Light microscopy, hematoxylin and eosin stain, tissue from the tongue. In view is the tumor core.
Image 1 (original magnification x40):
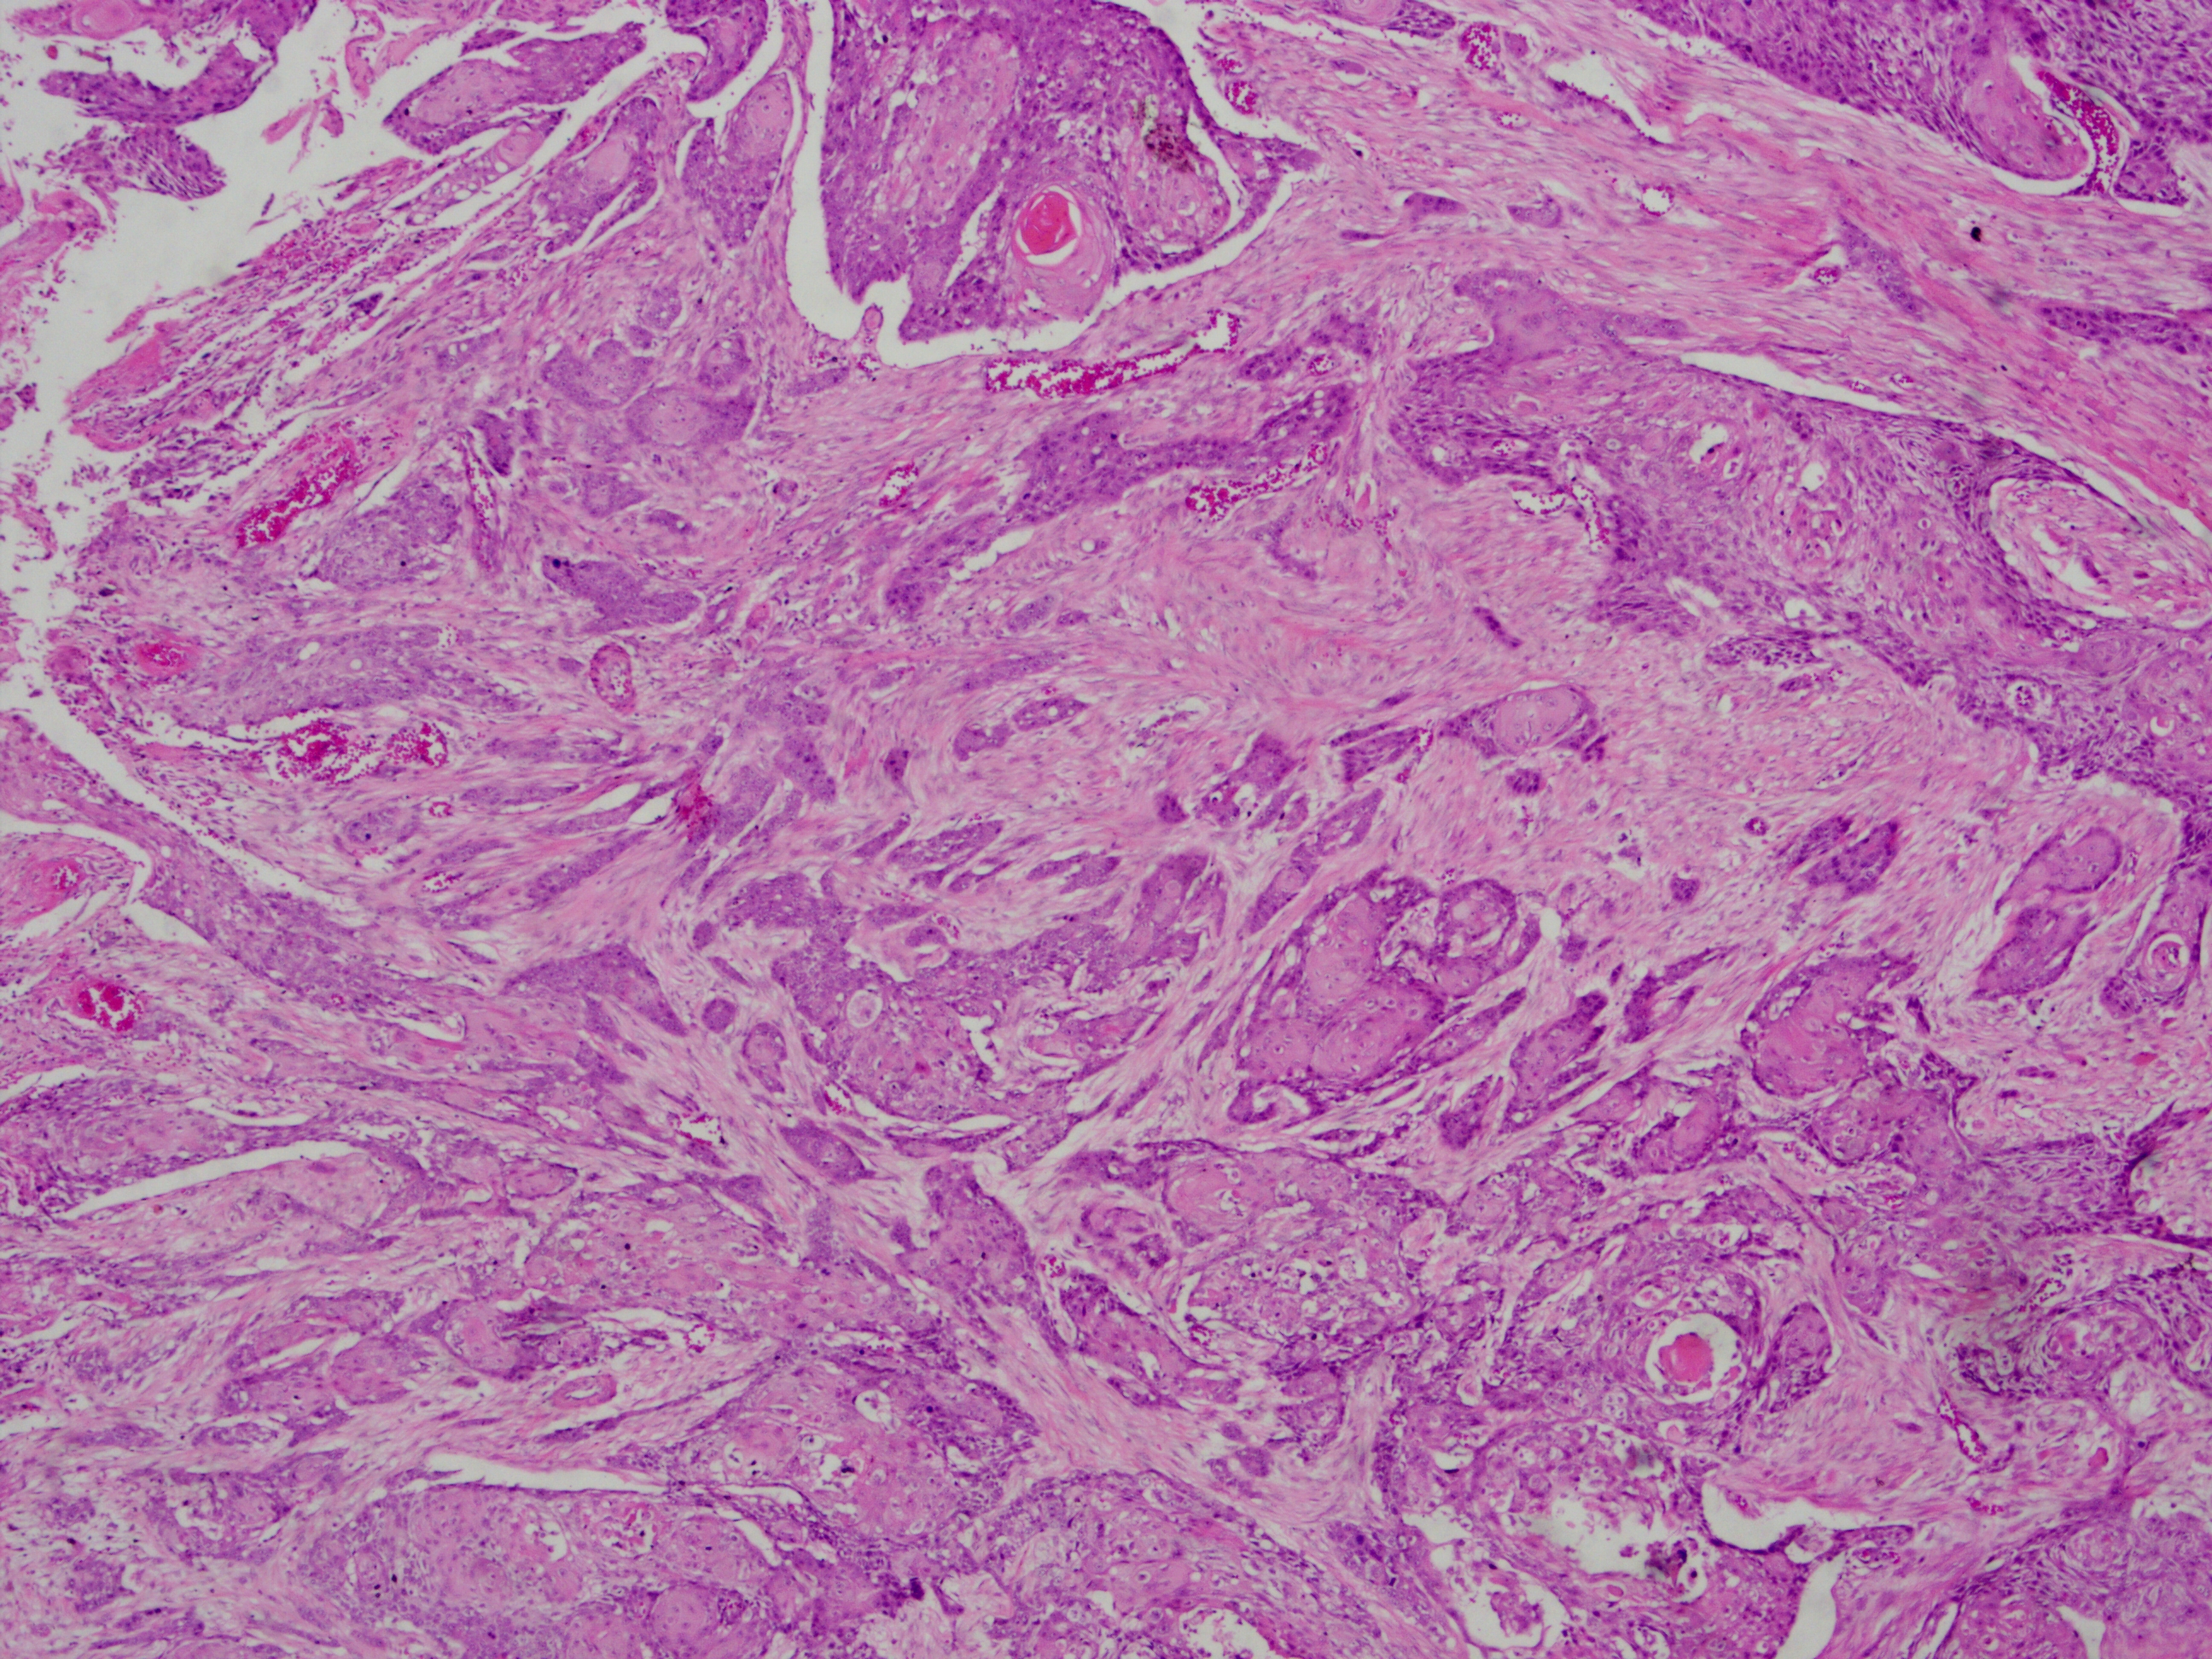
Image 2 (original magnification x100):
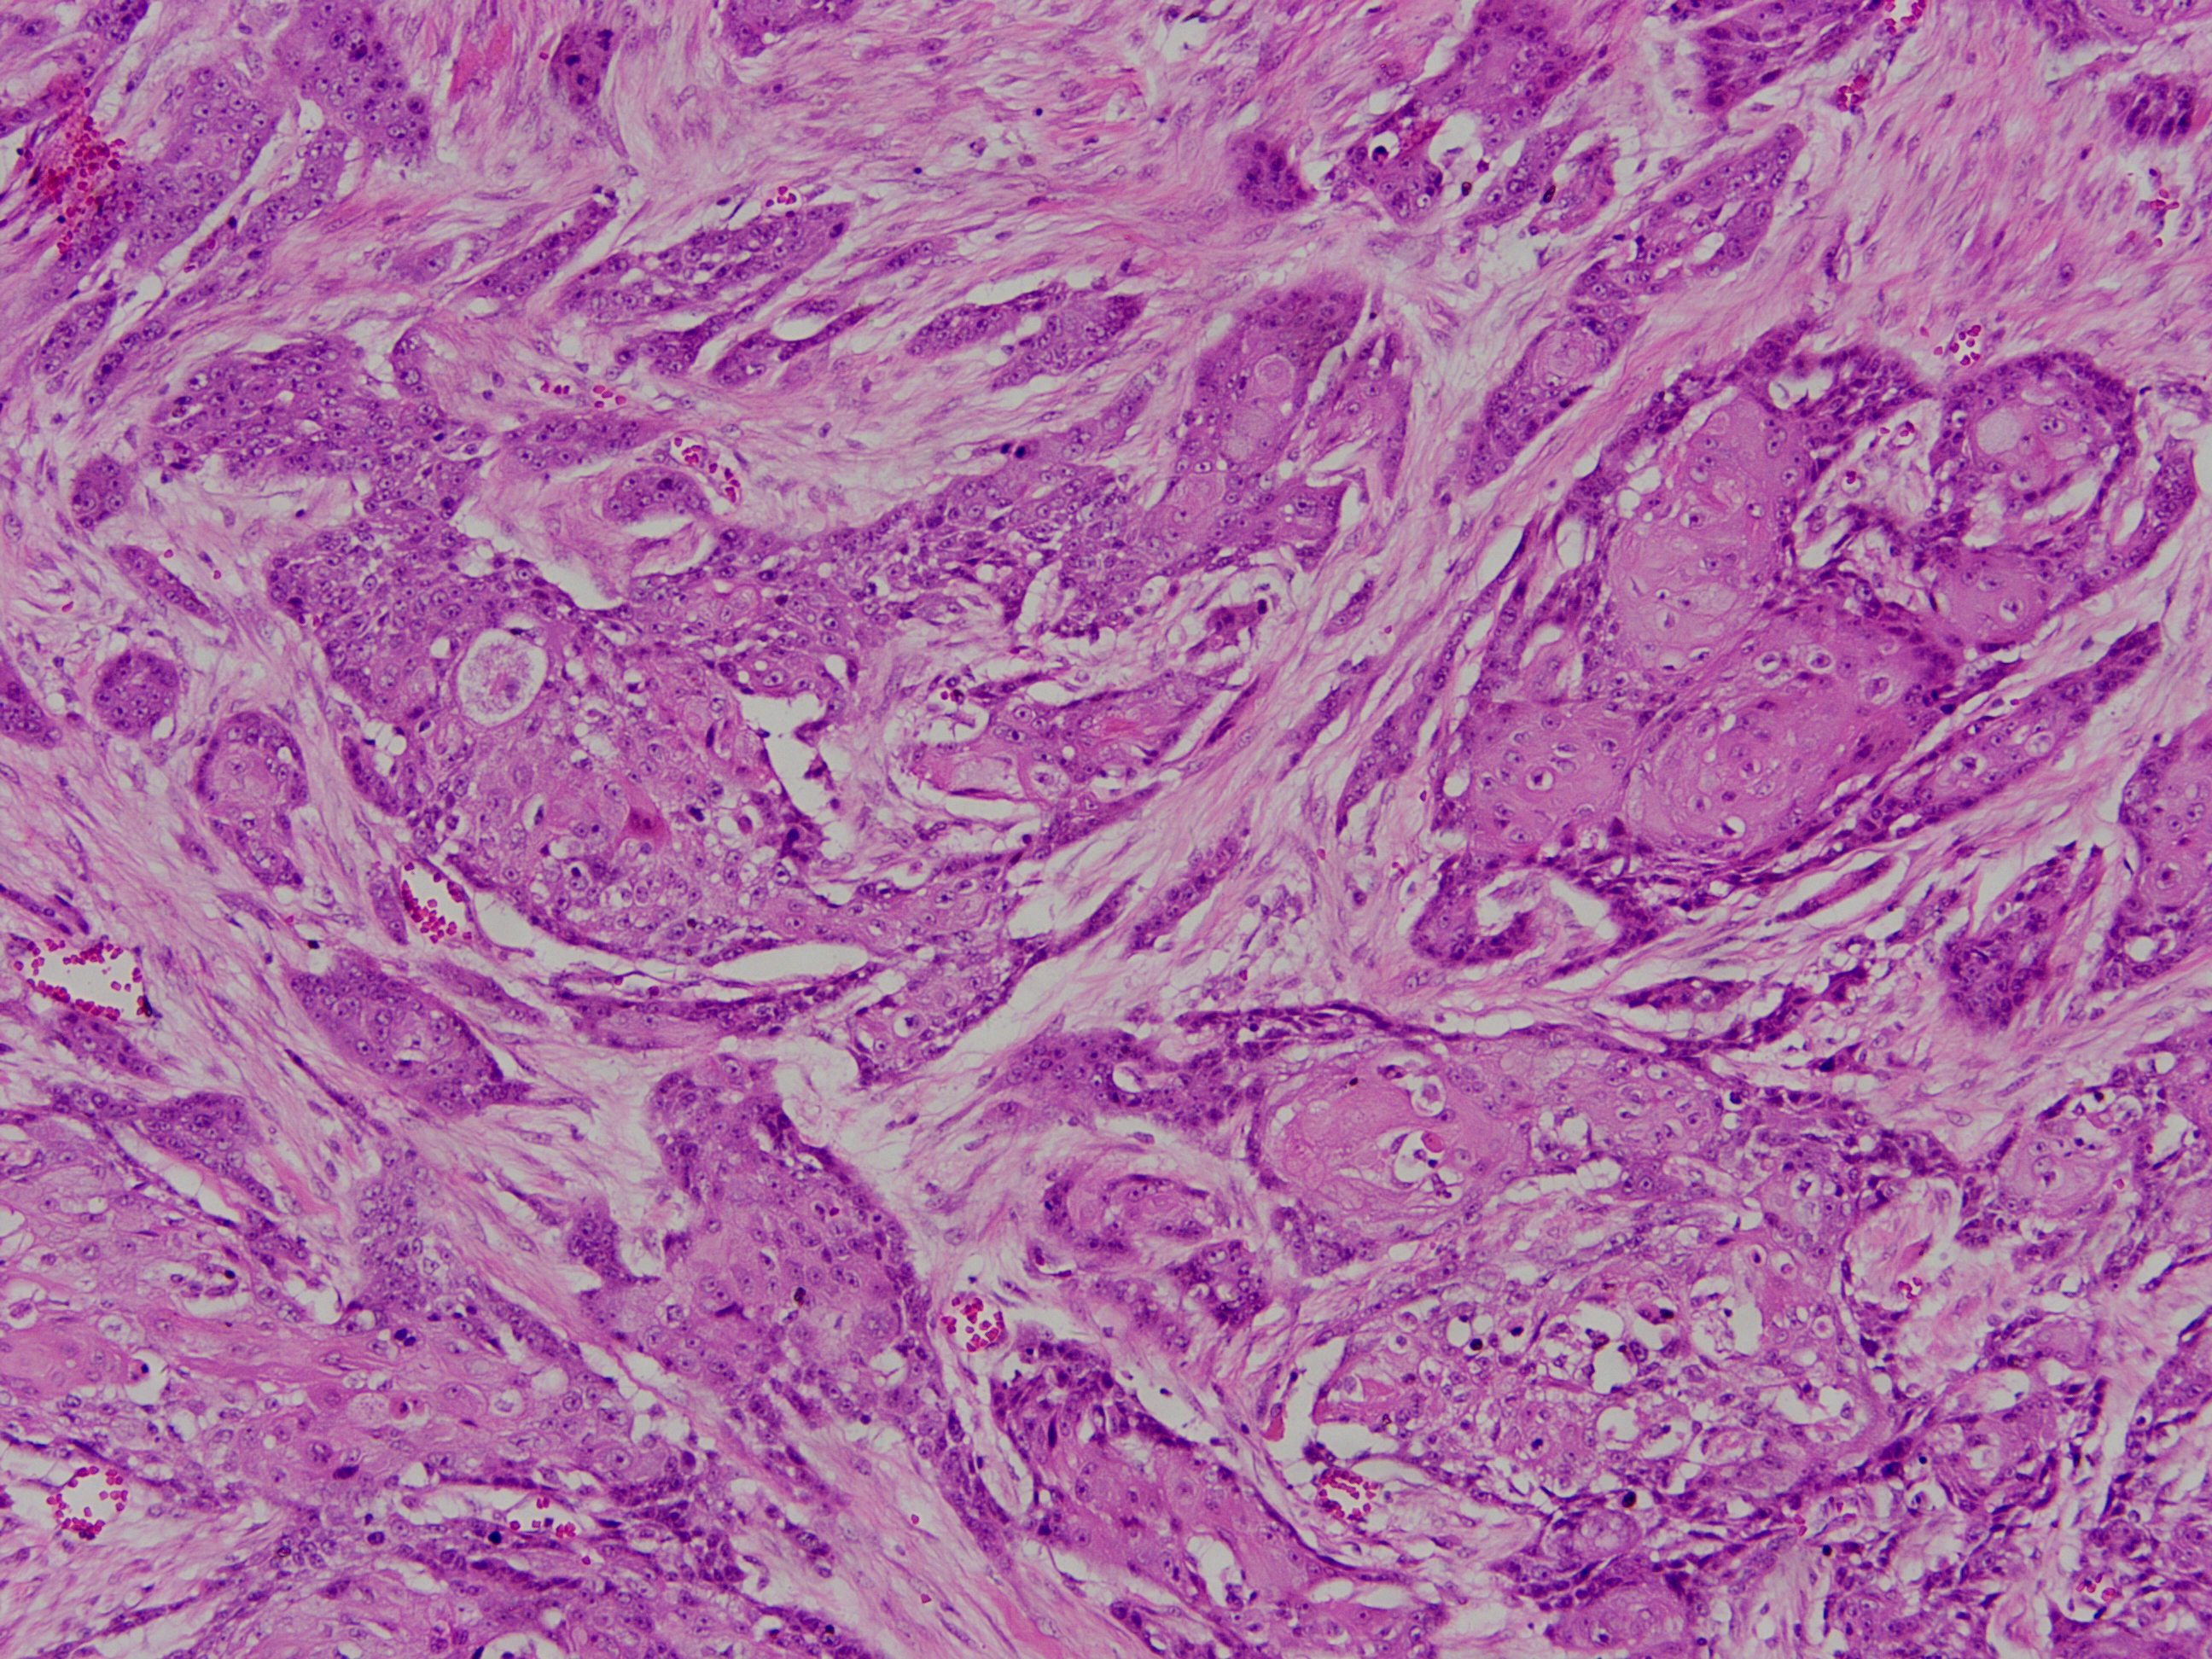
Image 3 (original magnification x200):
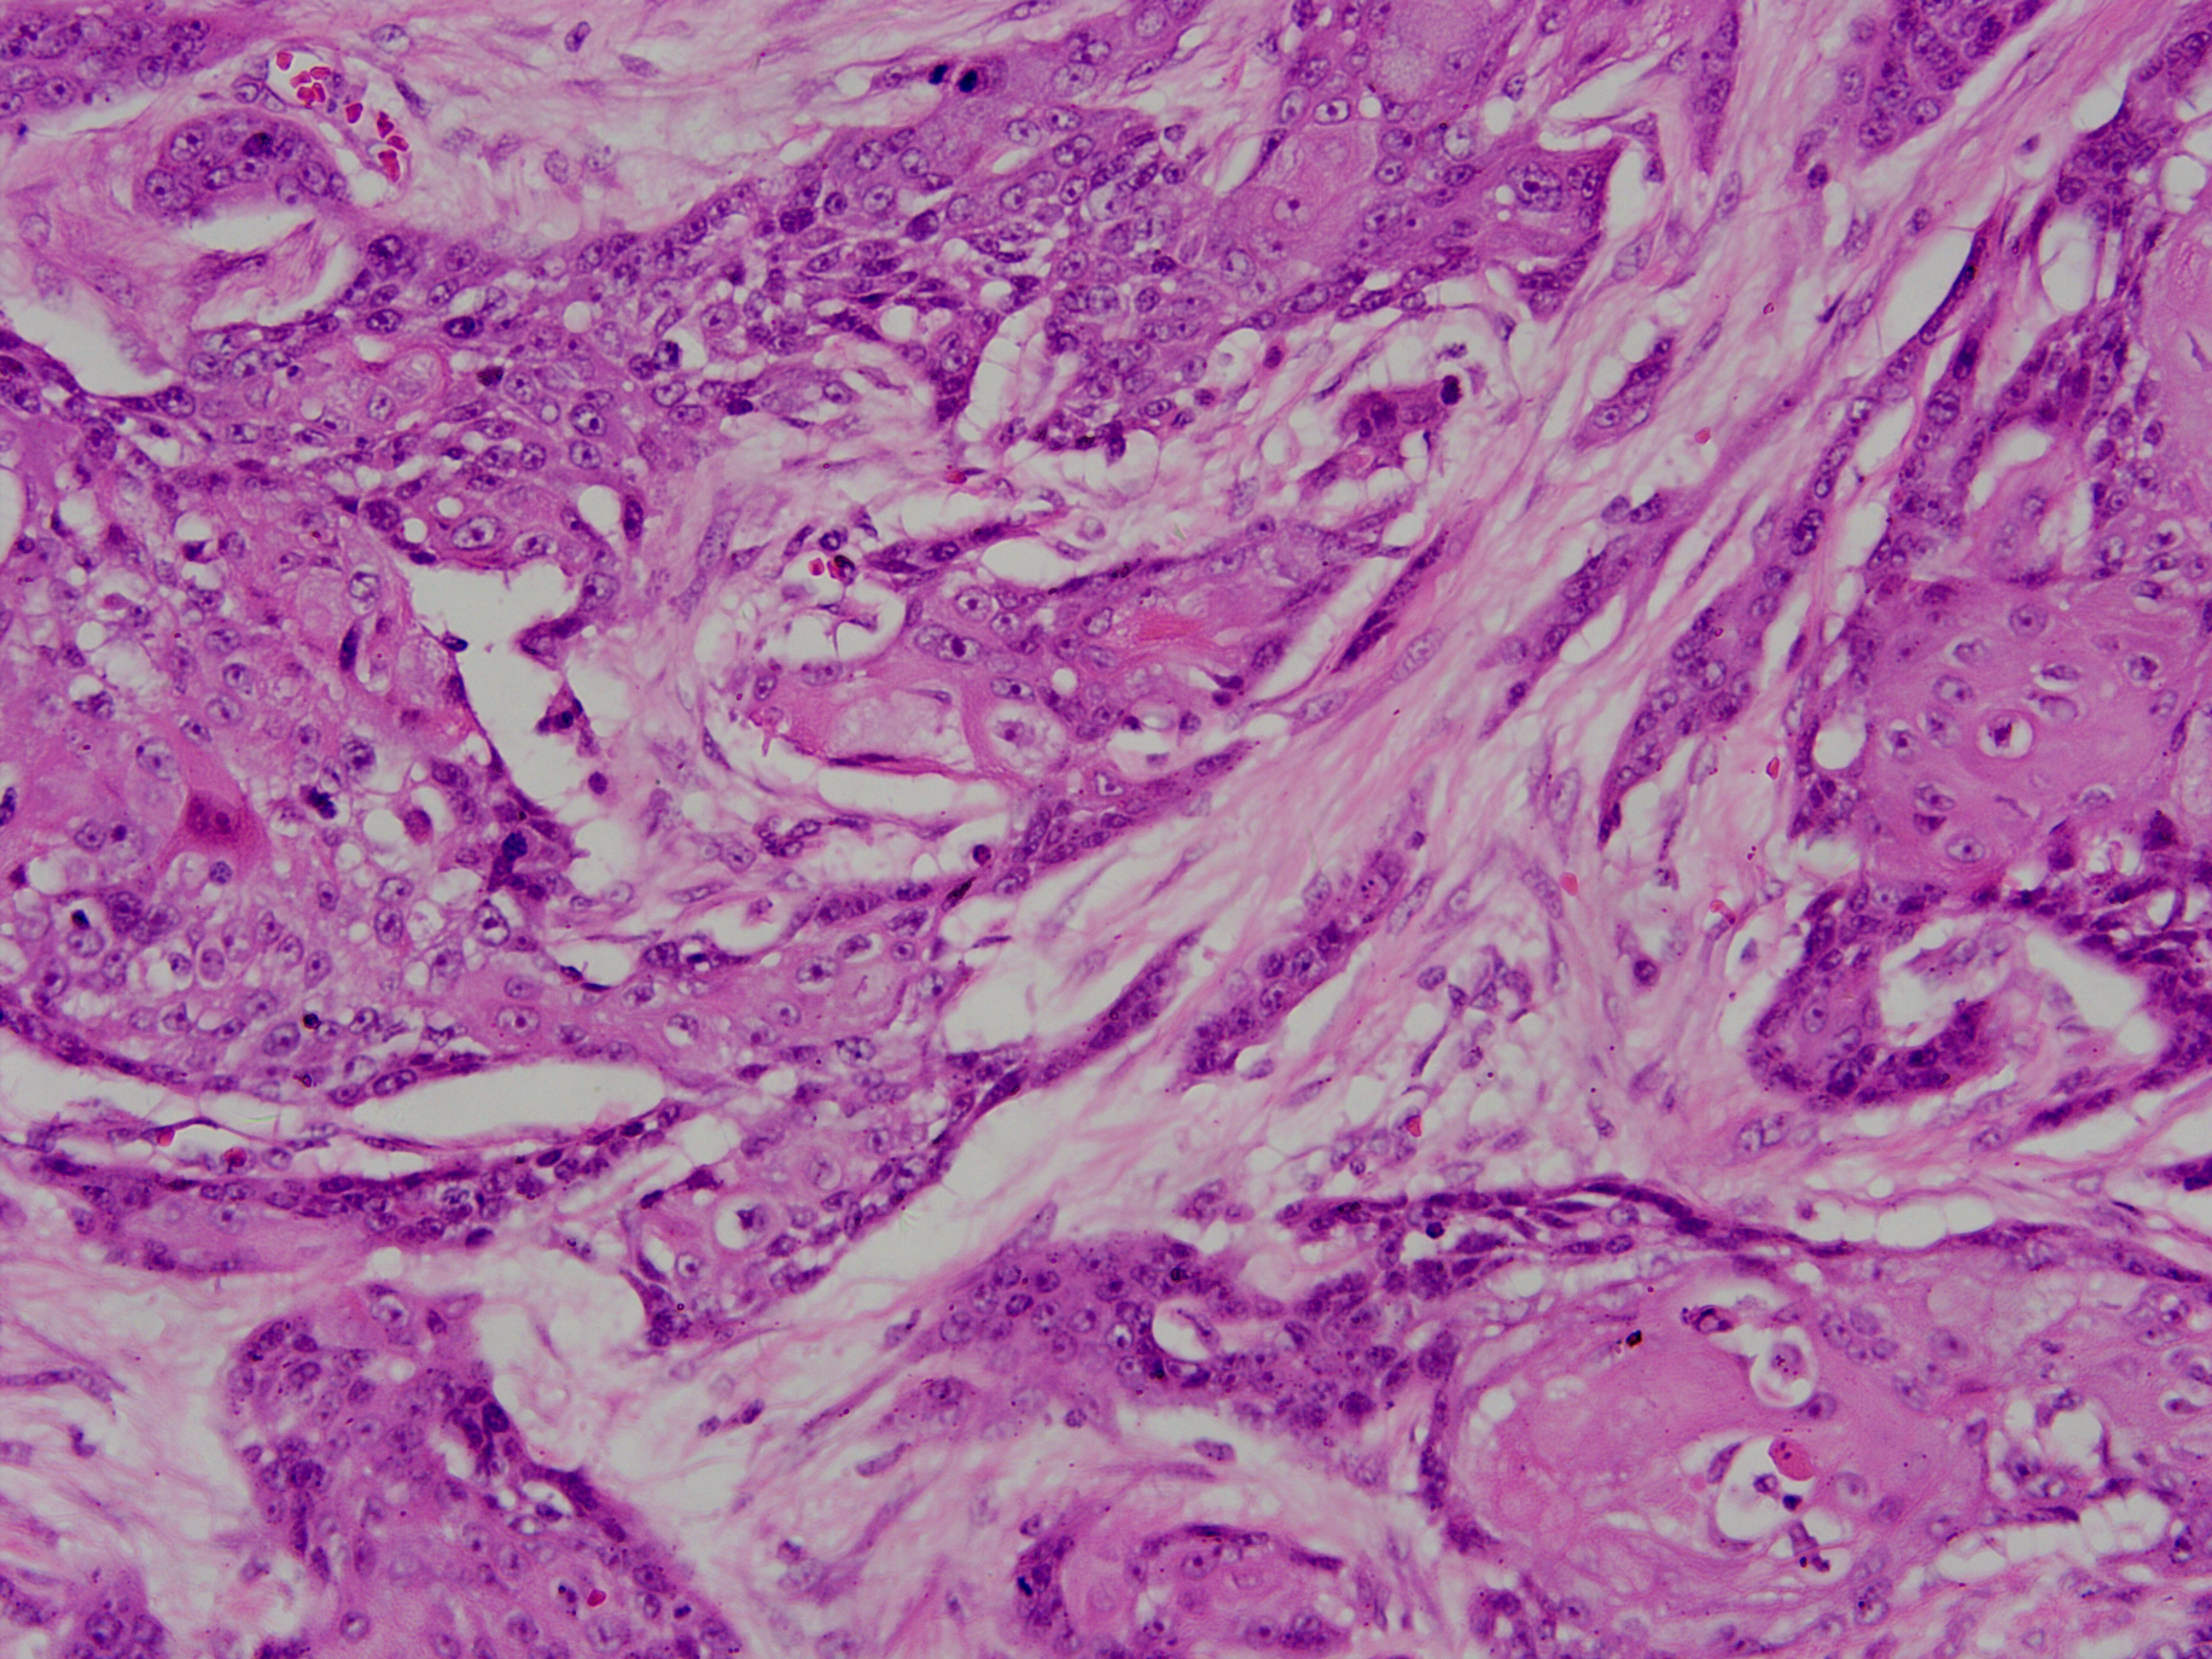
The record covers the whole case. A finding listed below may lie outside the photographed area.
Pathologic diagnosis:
Well differentiated oral squamous cell carcinoma.
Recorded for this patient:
The patient's record lists intravascular tumor emboli and regional lymph node metastasis. There is no record of perineural invasion. The surgical margin was recorded as negative.